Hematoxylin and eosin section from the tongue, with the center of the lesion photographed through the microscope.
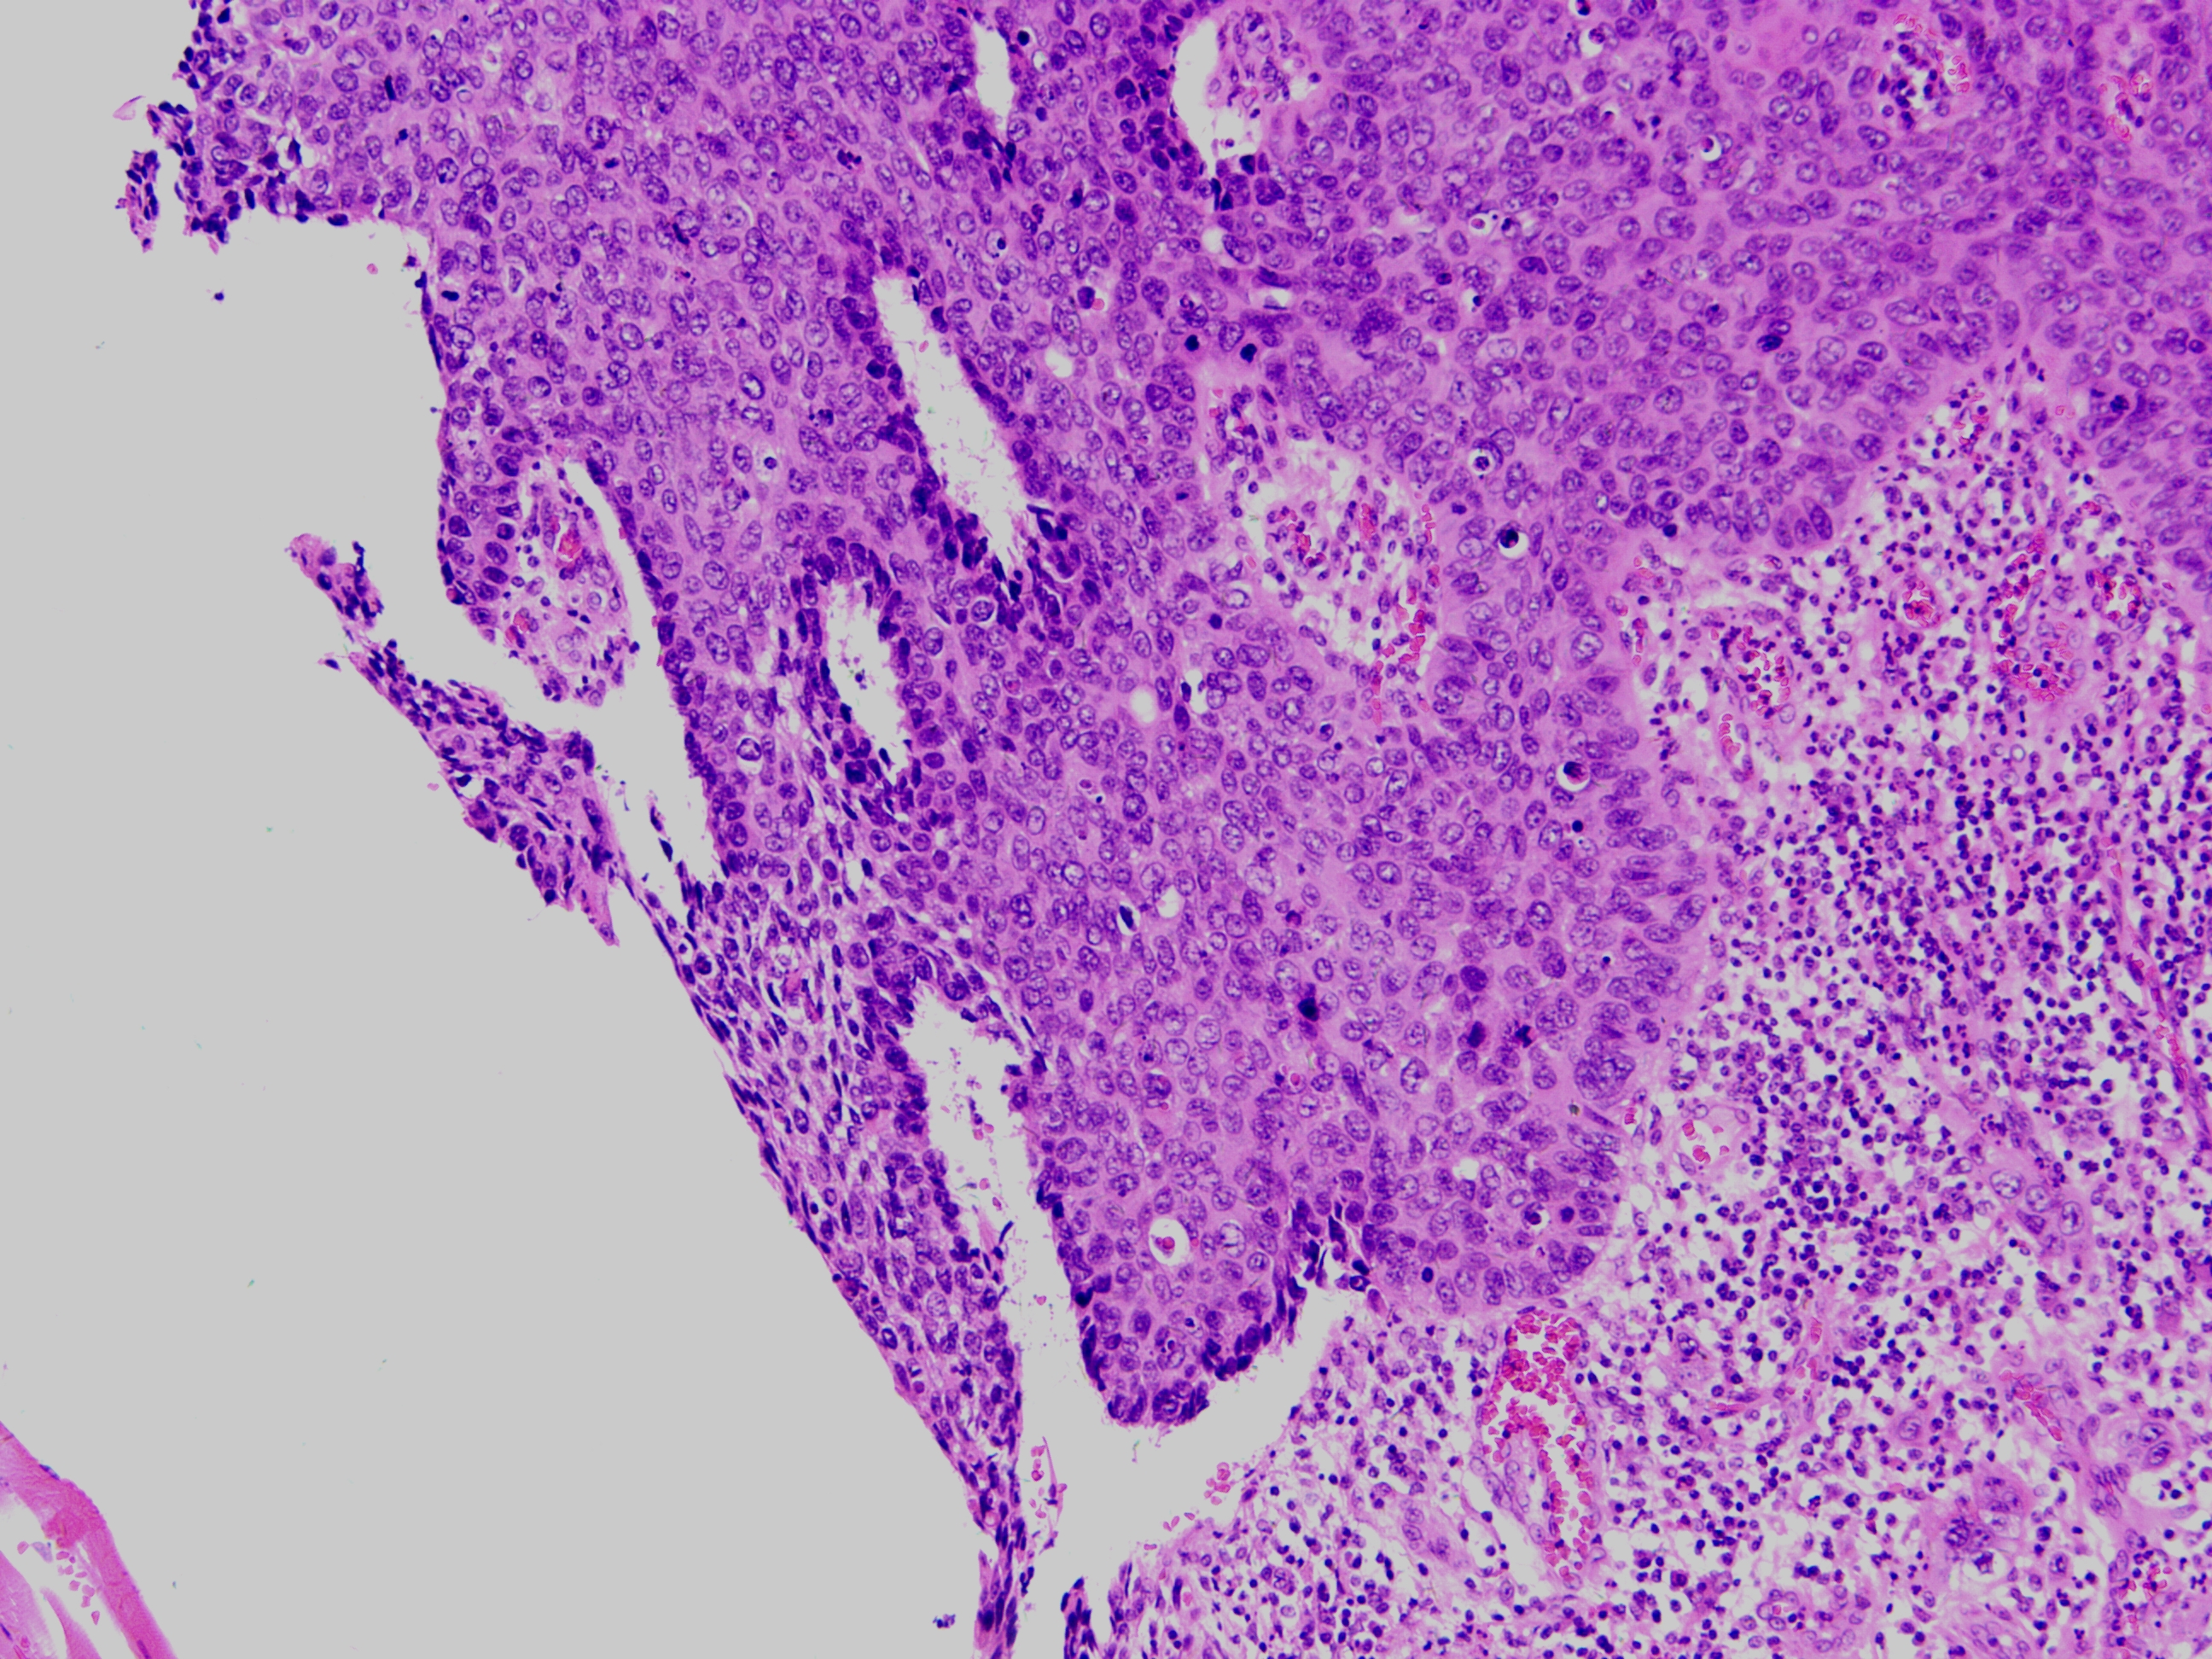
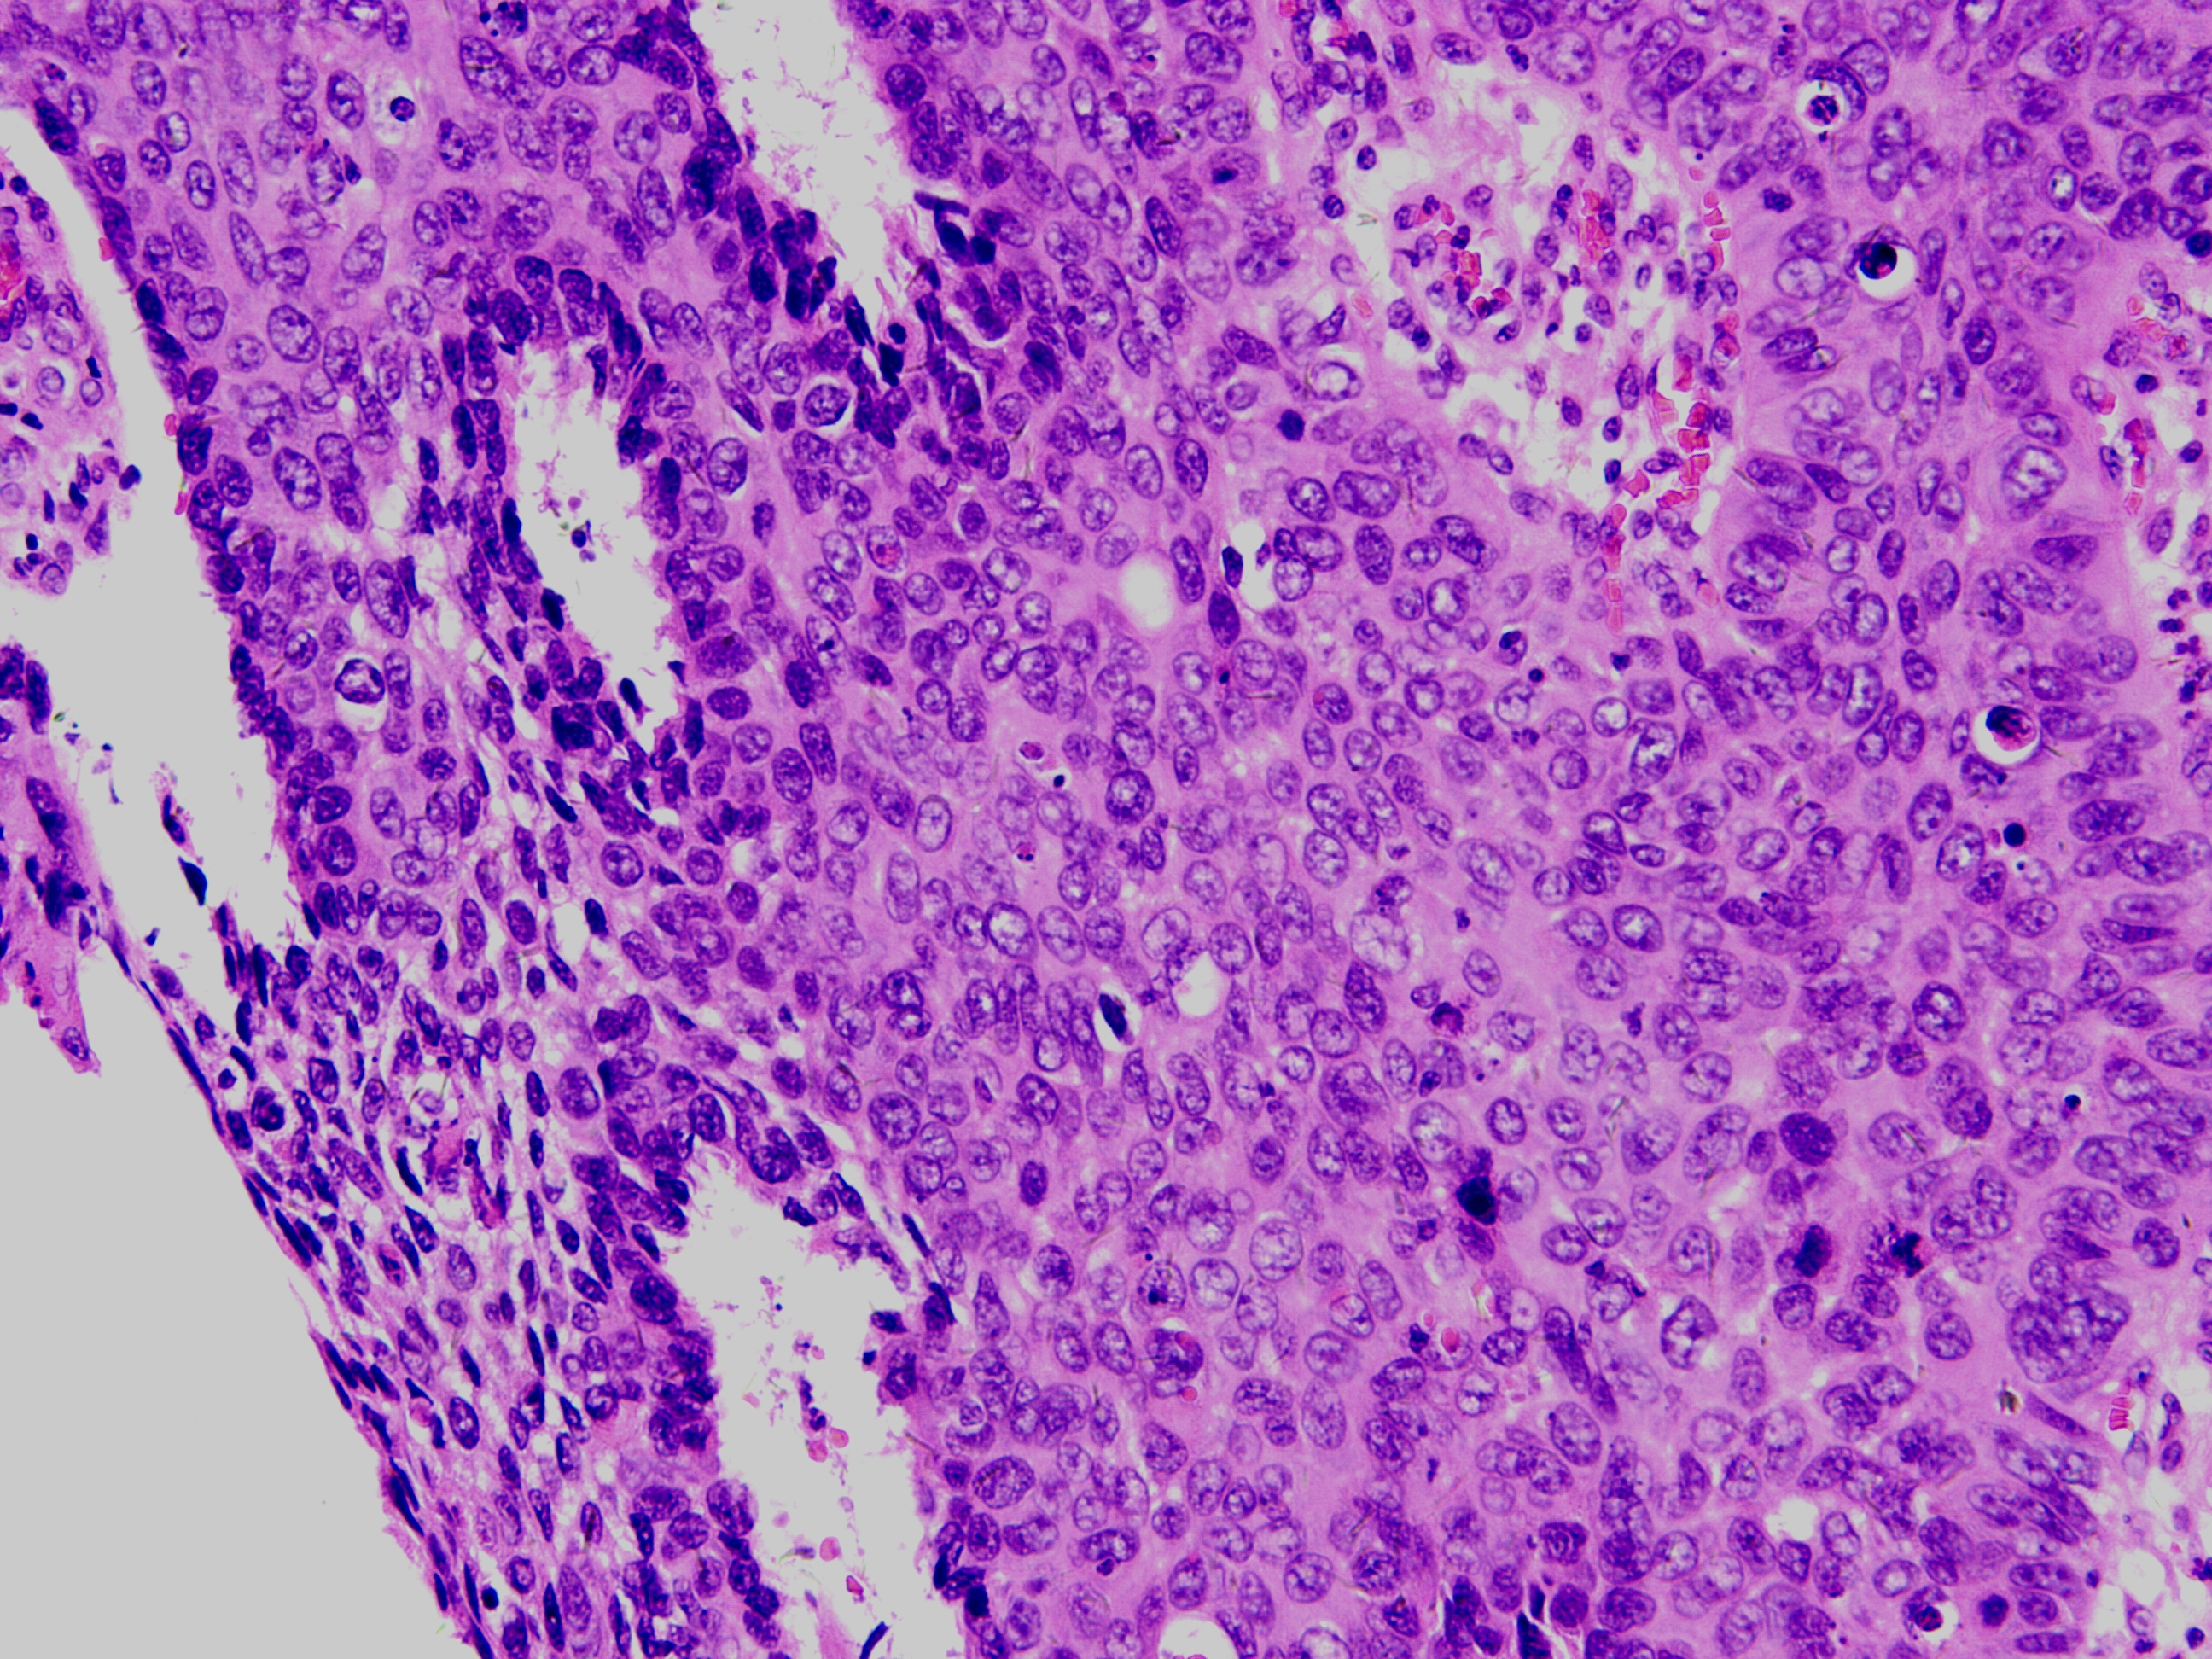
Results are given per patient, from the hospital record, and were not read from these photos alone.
The recorded diagnosis is squamous cell carcinoma, poorly differentiated. There is no record of intravascular tumor emboli, perineural invasion or regional lymph node metastasis. The record gives the surgical margin as negative.